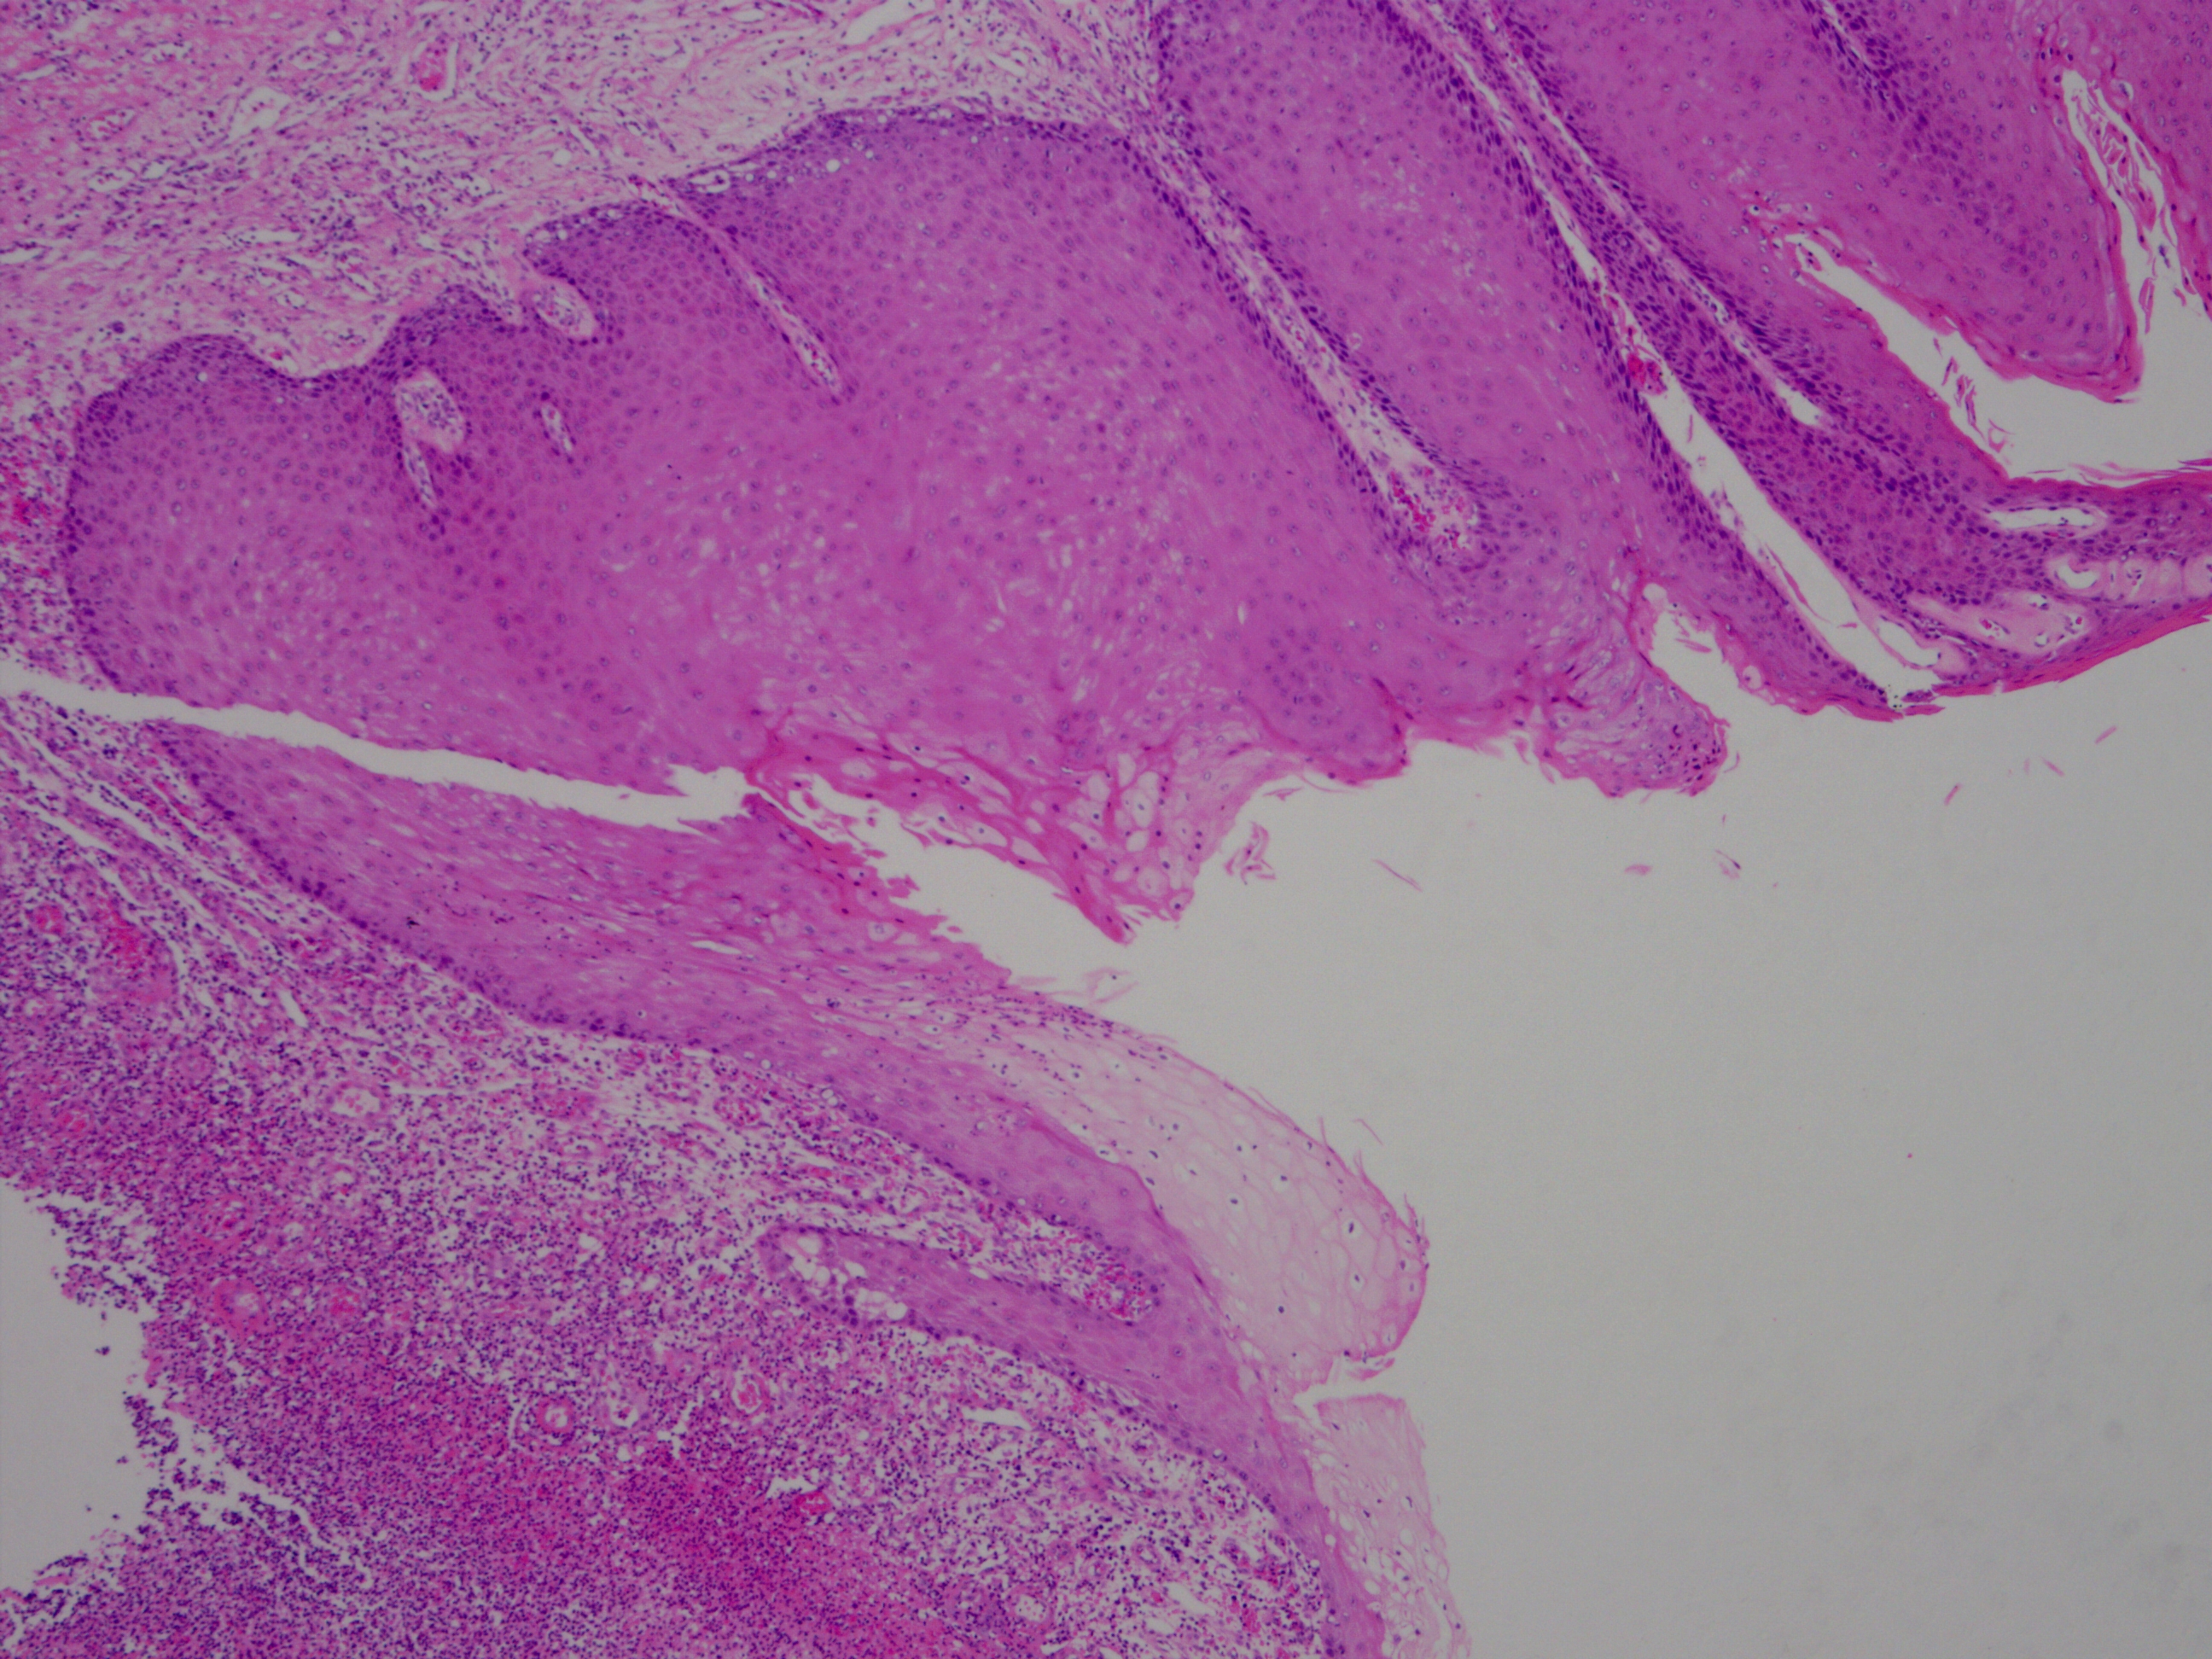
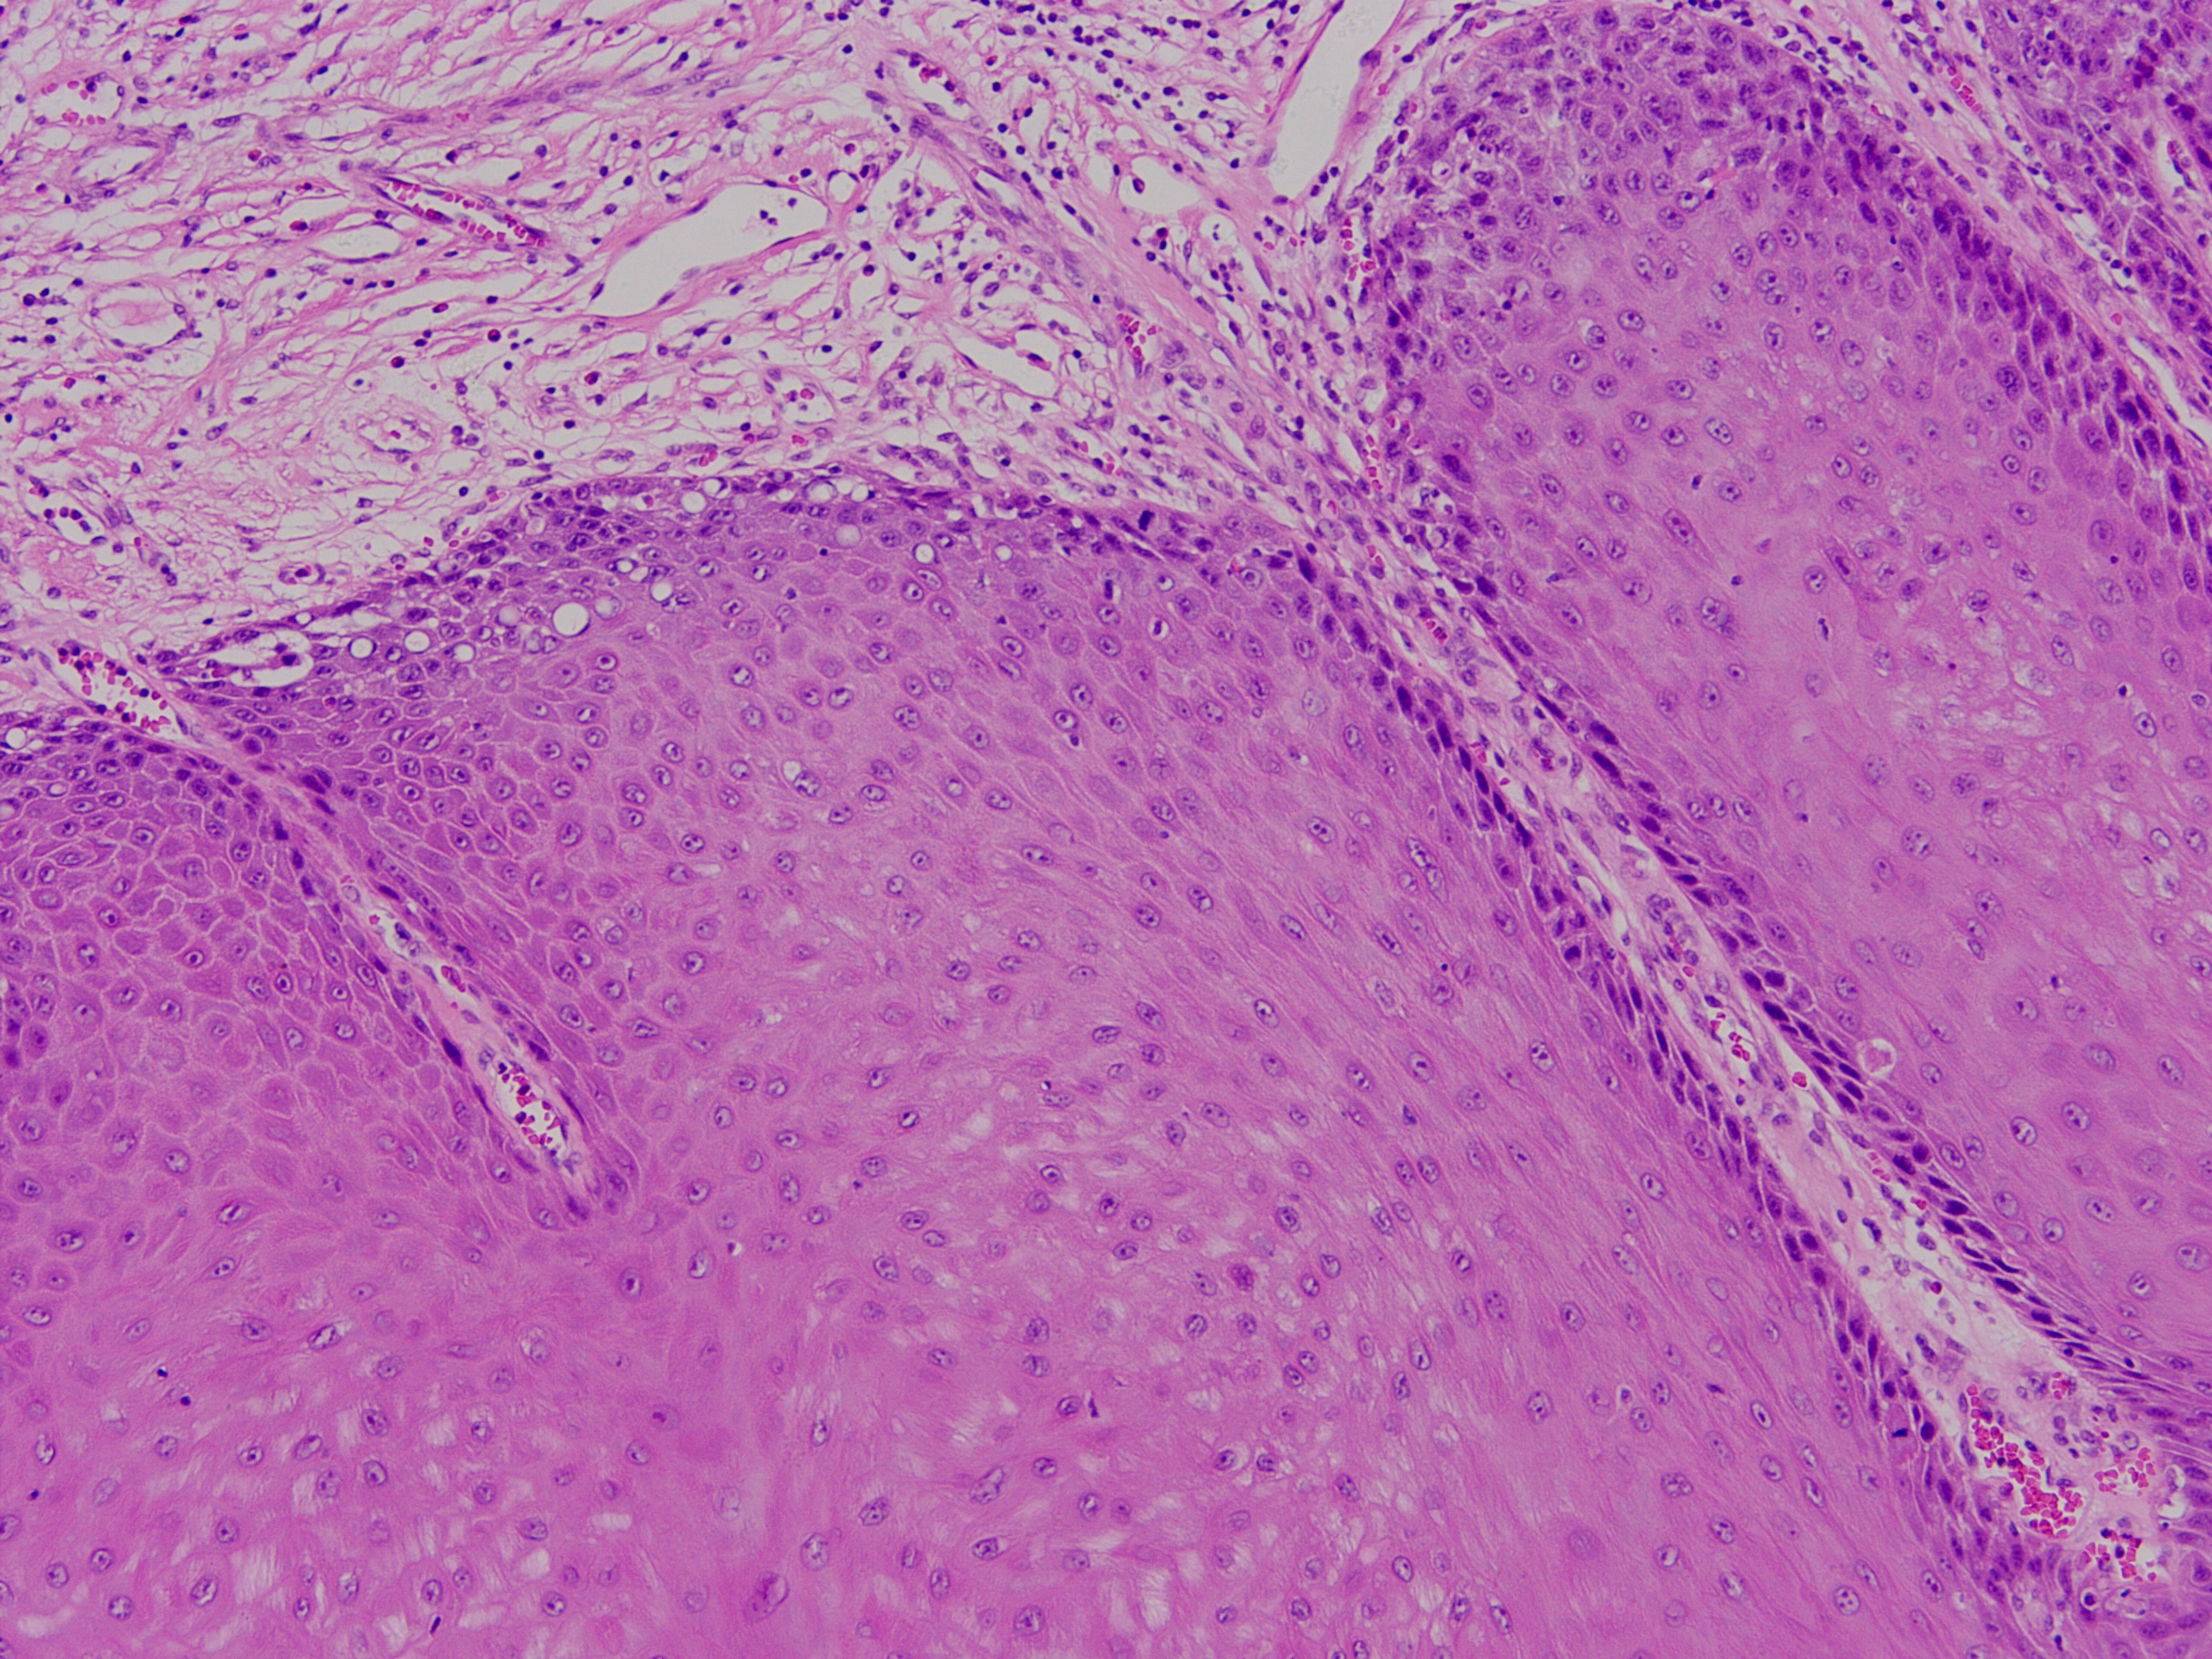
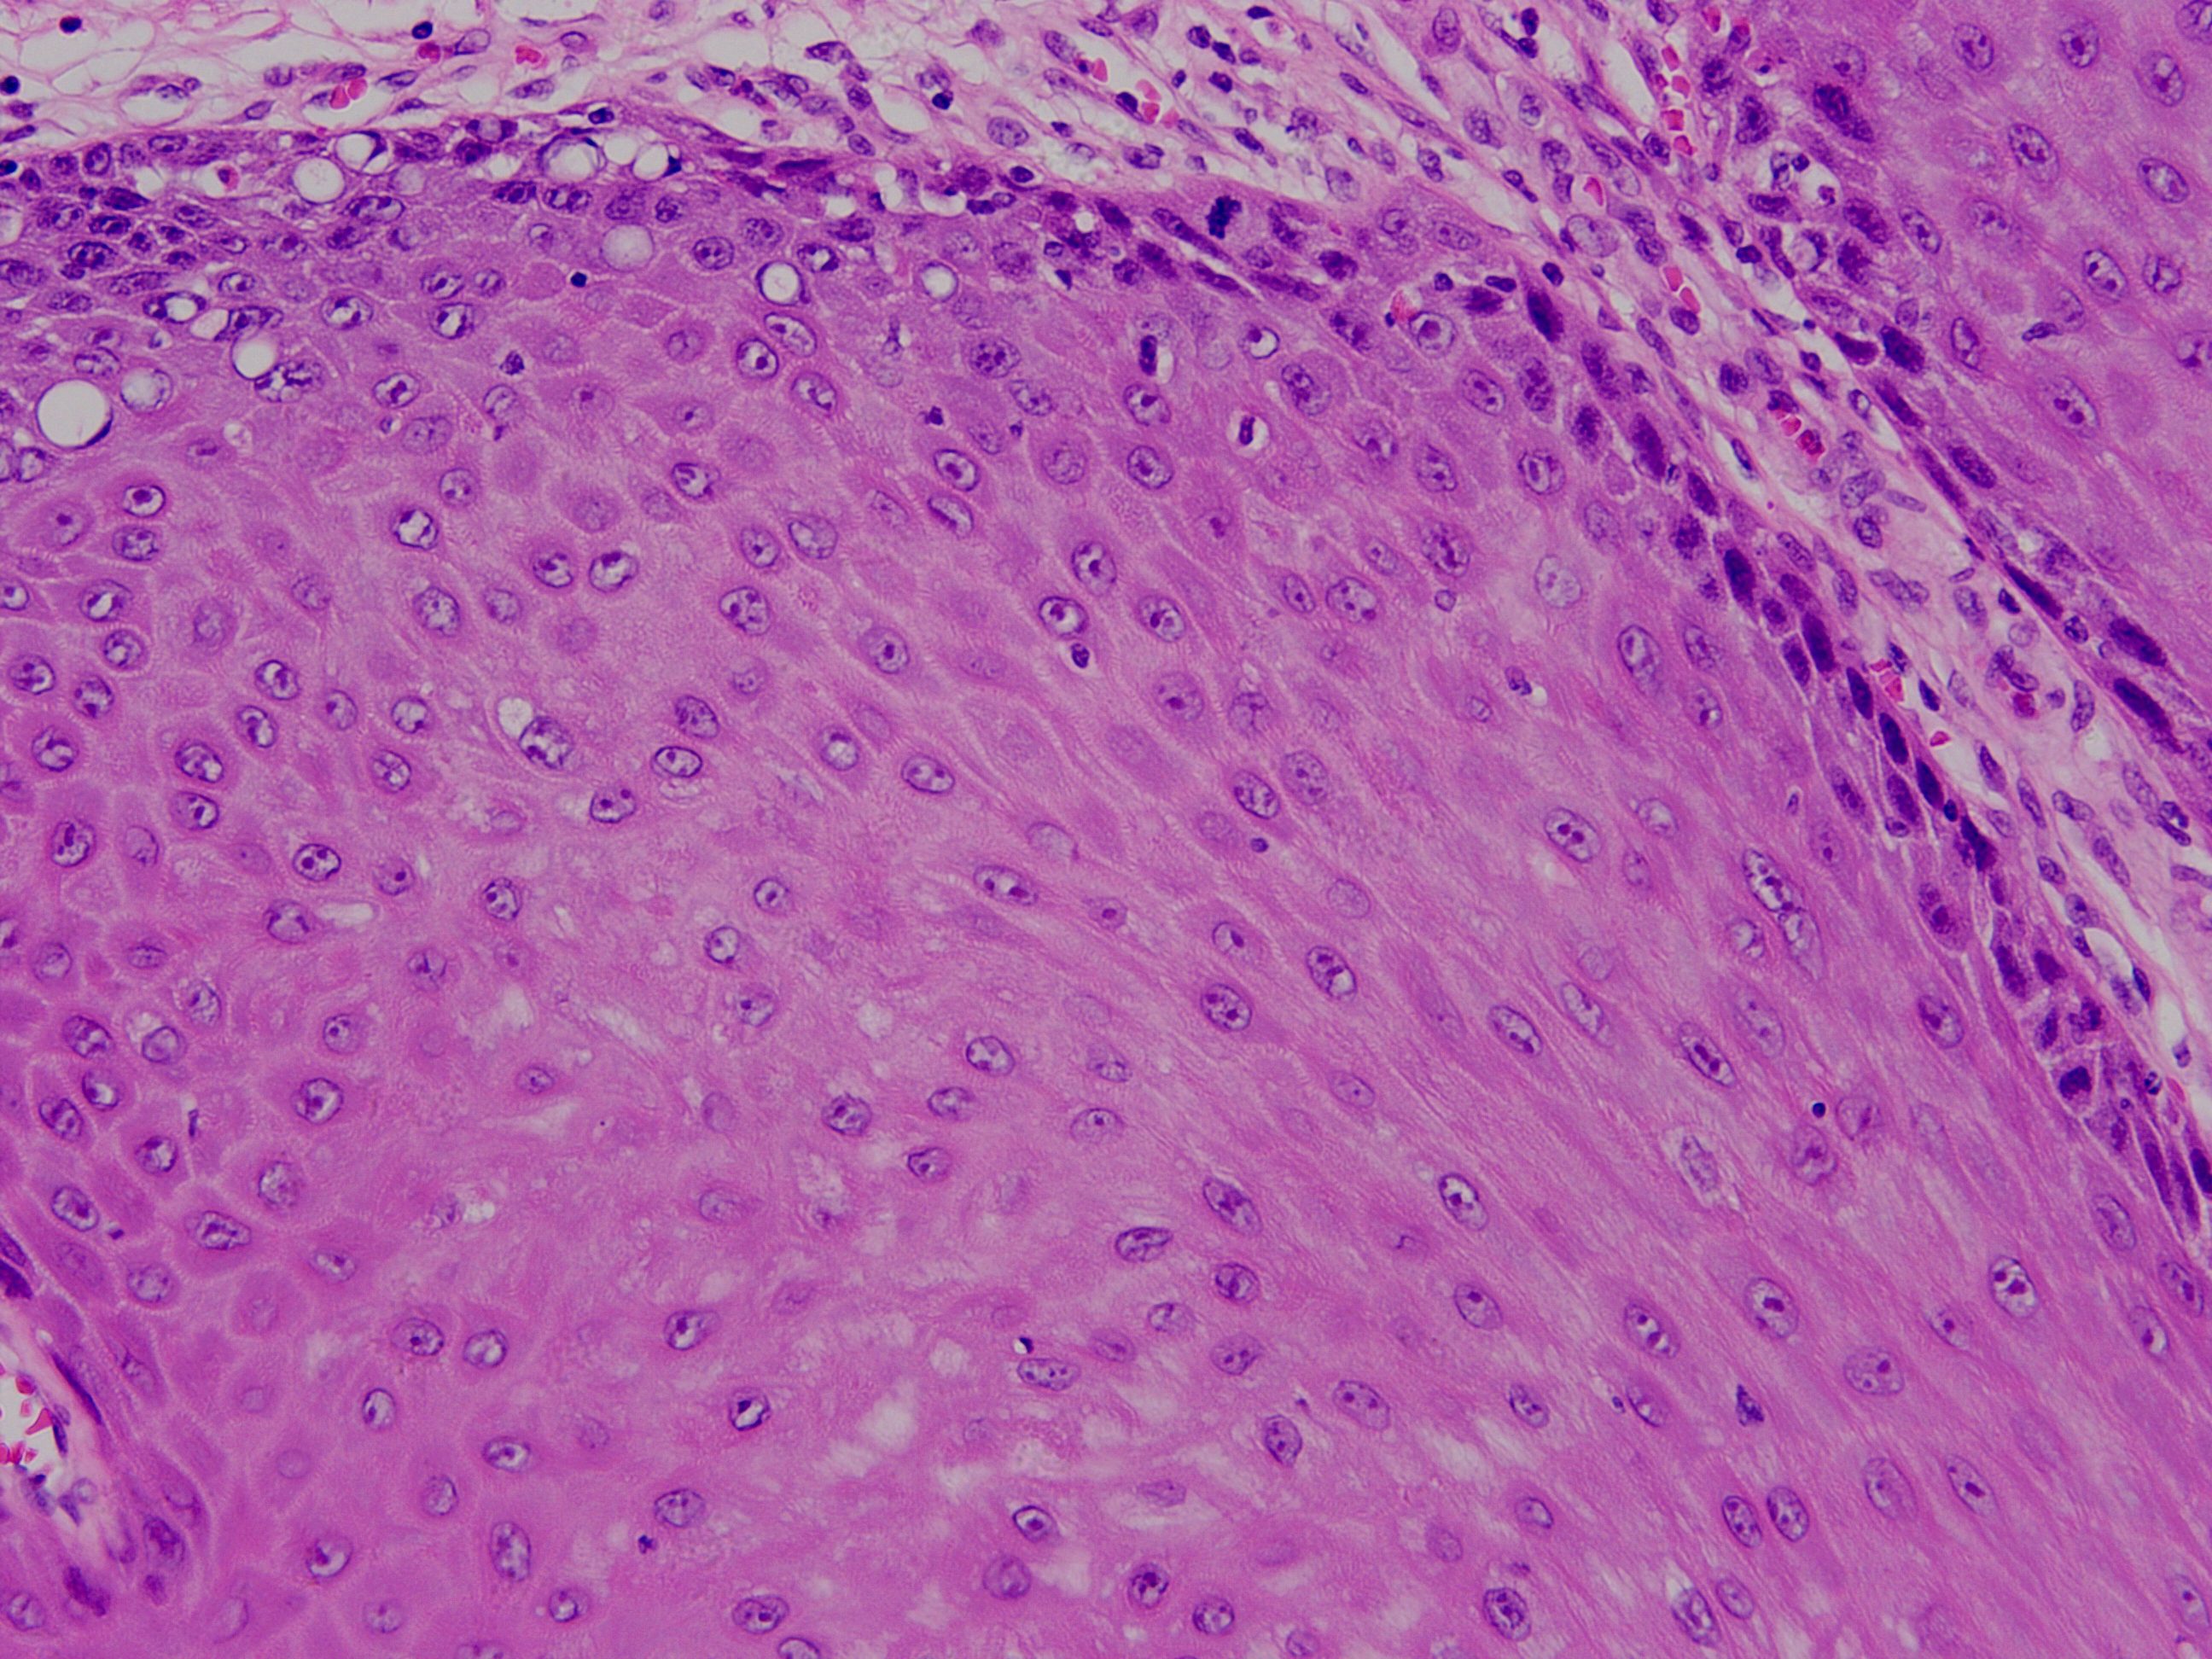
Formalin-fixed, paraffin-embedded tissue from the inner cheek, stained with H&E; three microscope photos from the tumor at original magnifications of x40, x100 and x200, in that order.
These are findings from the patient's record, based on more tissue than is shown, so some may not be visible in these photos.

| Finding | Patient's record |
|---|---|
| Diagnosis | oral squamous cell carcinoma |
| Histologic grade | well differentiated |
| Vascular invasion | not recorded |
| Perineural invasion | not recorded |
| Lymph node metastasis | not recorded |
| Surgical margin | negative |